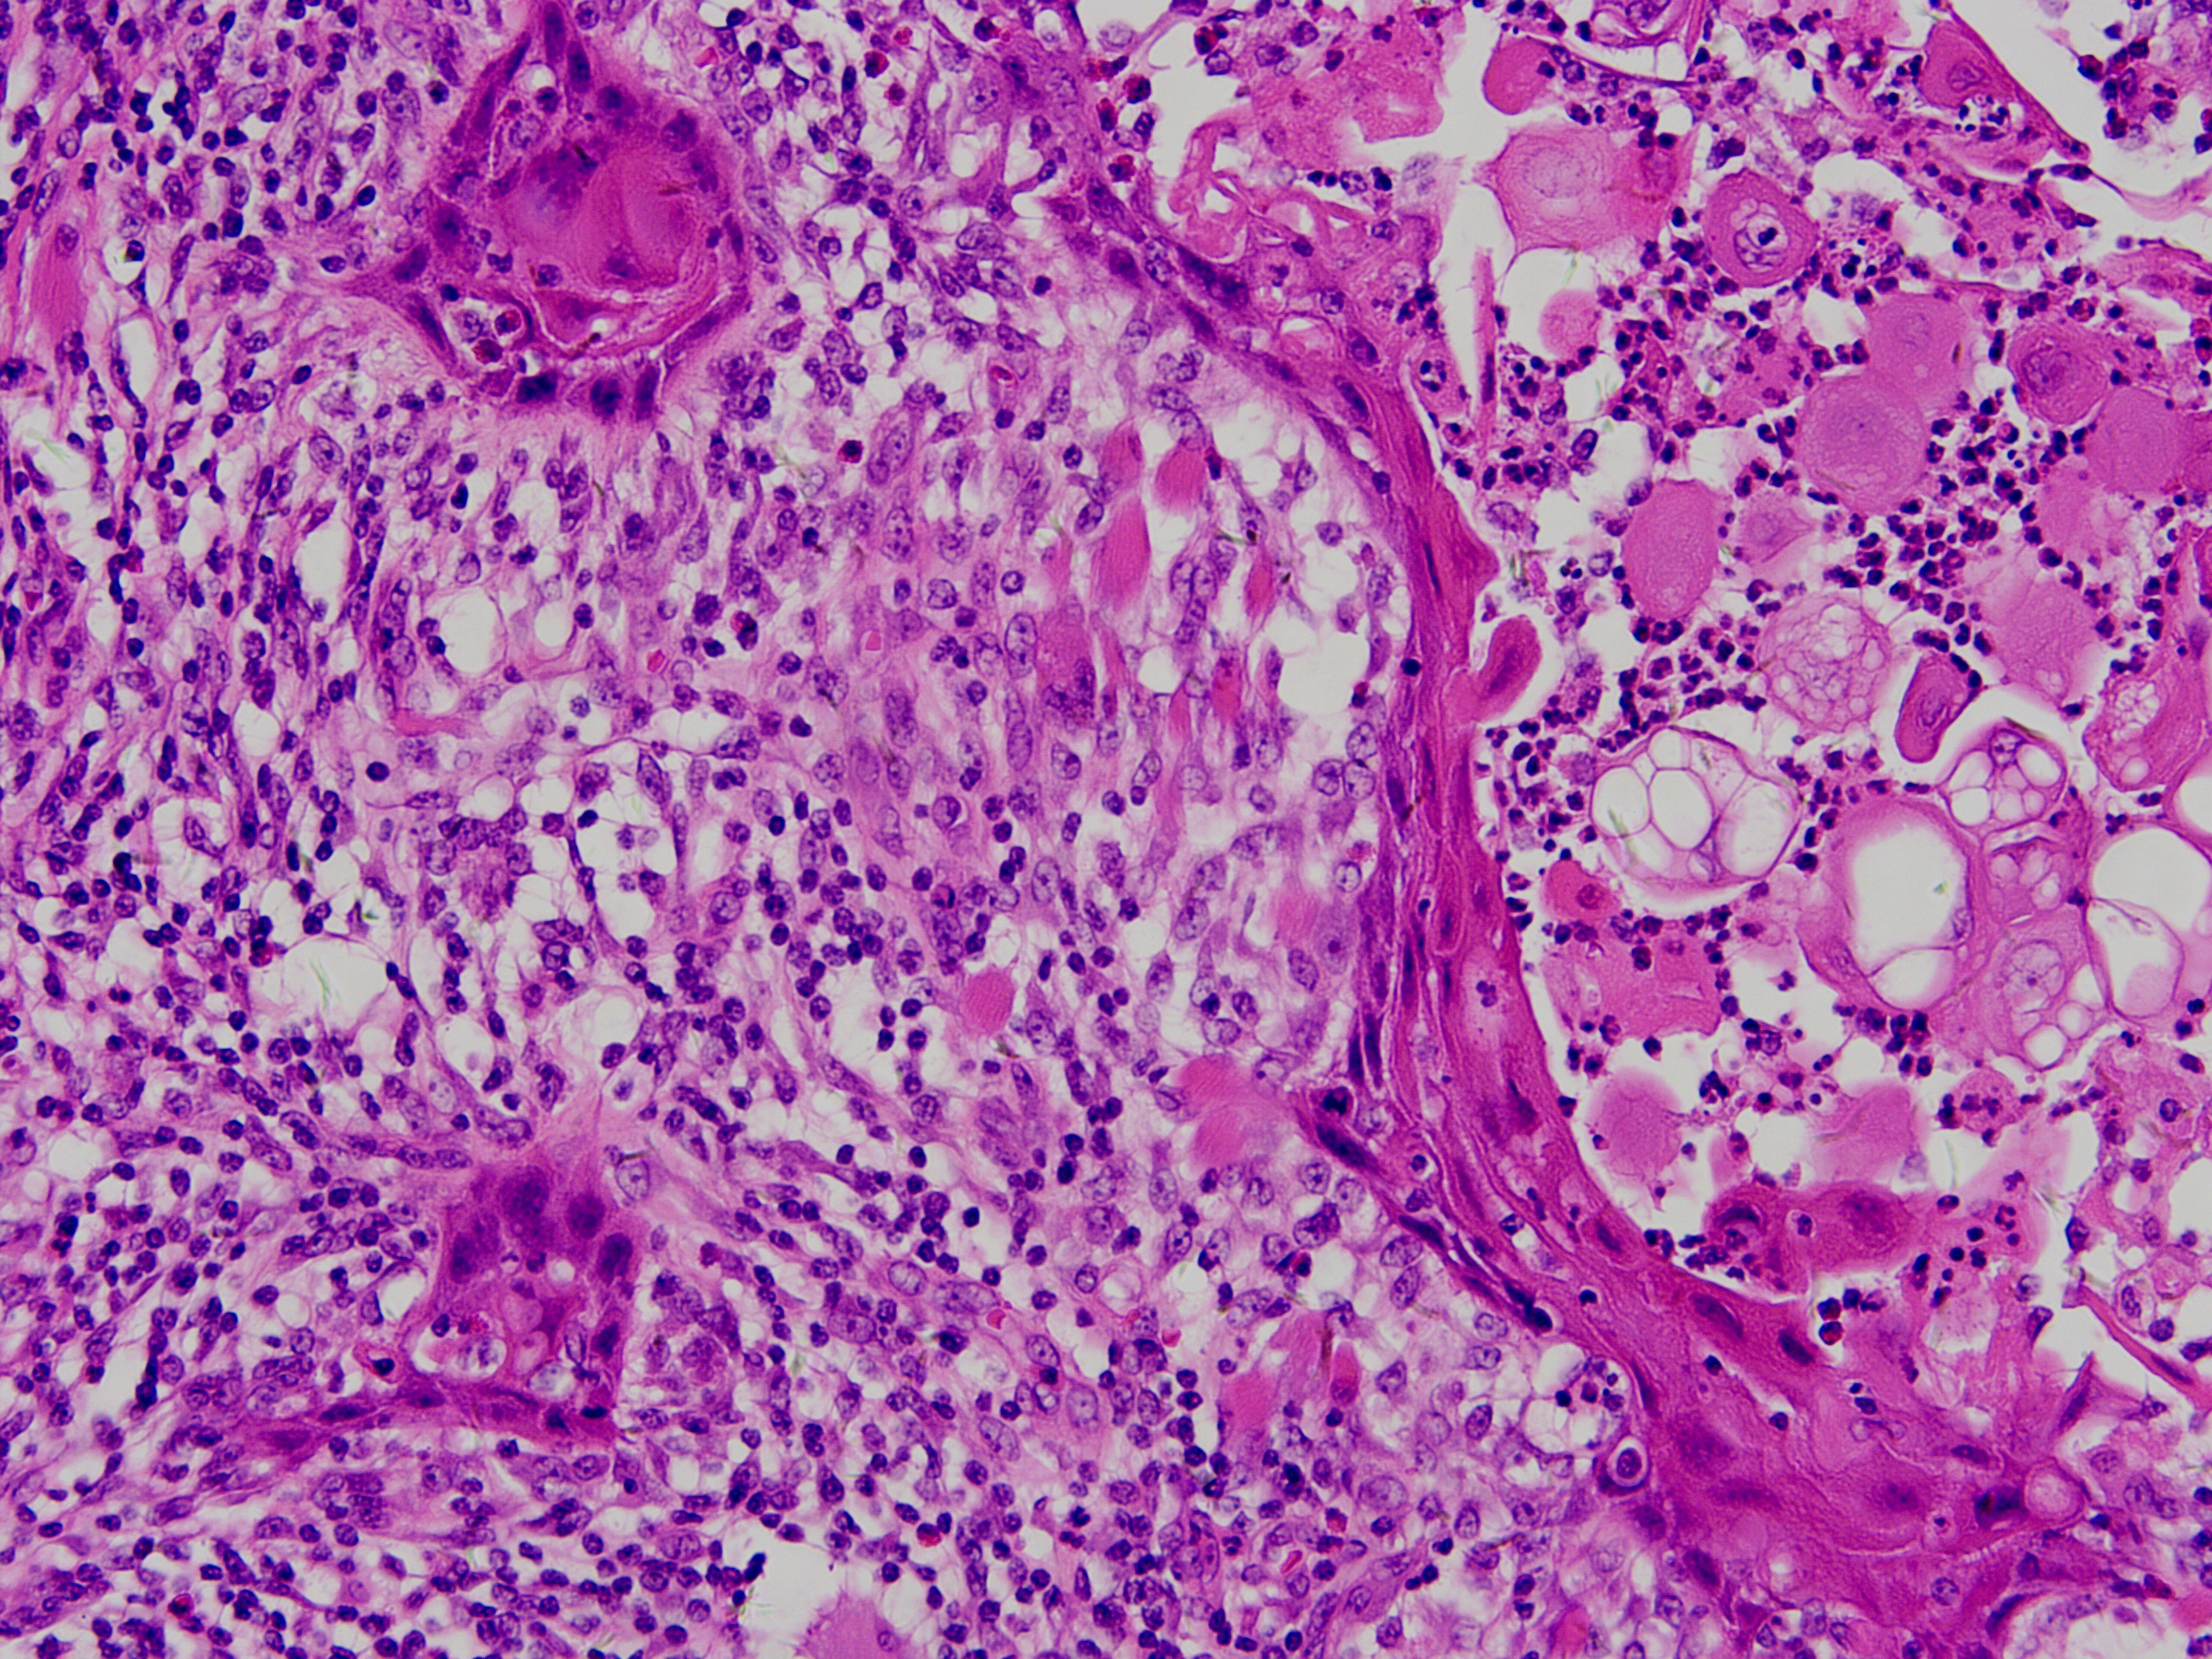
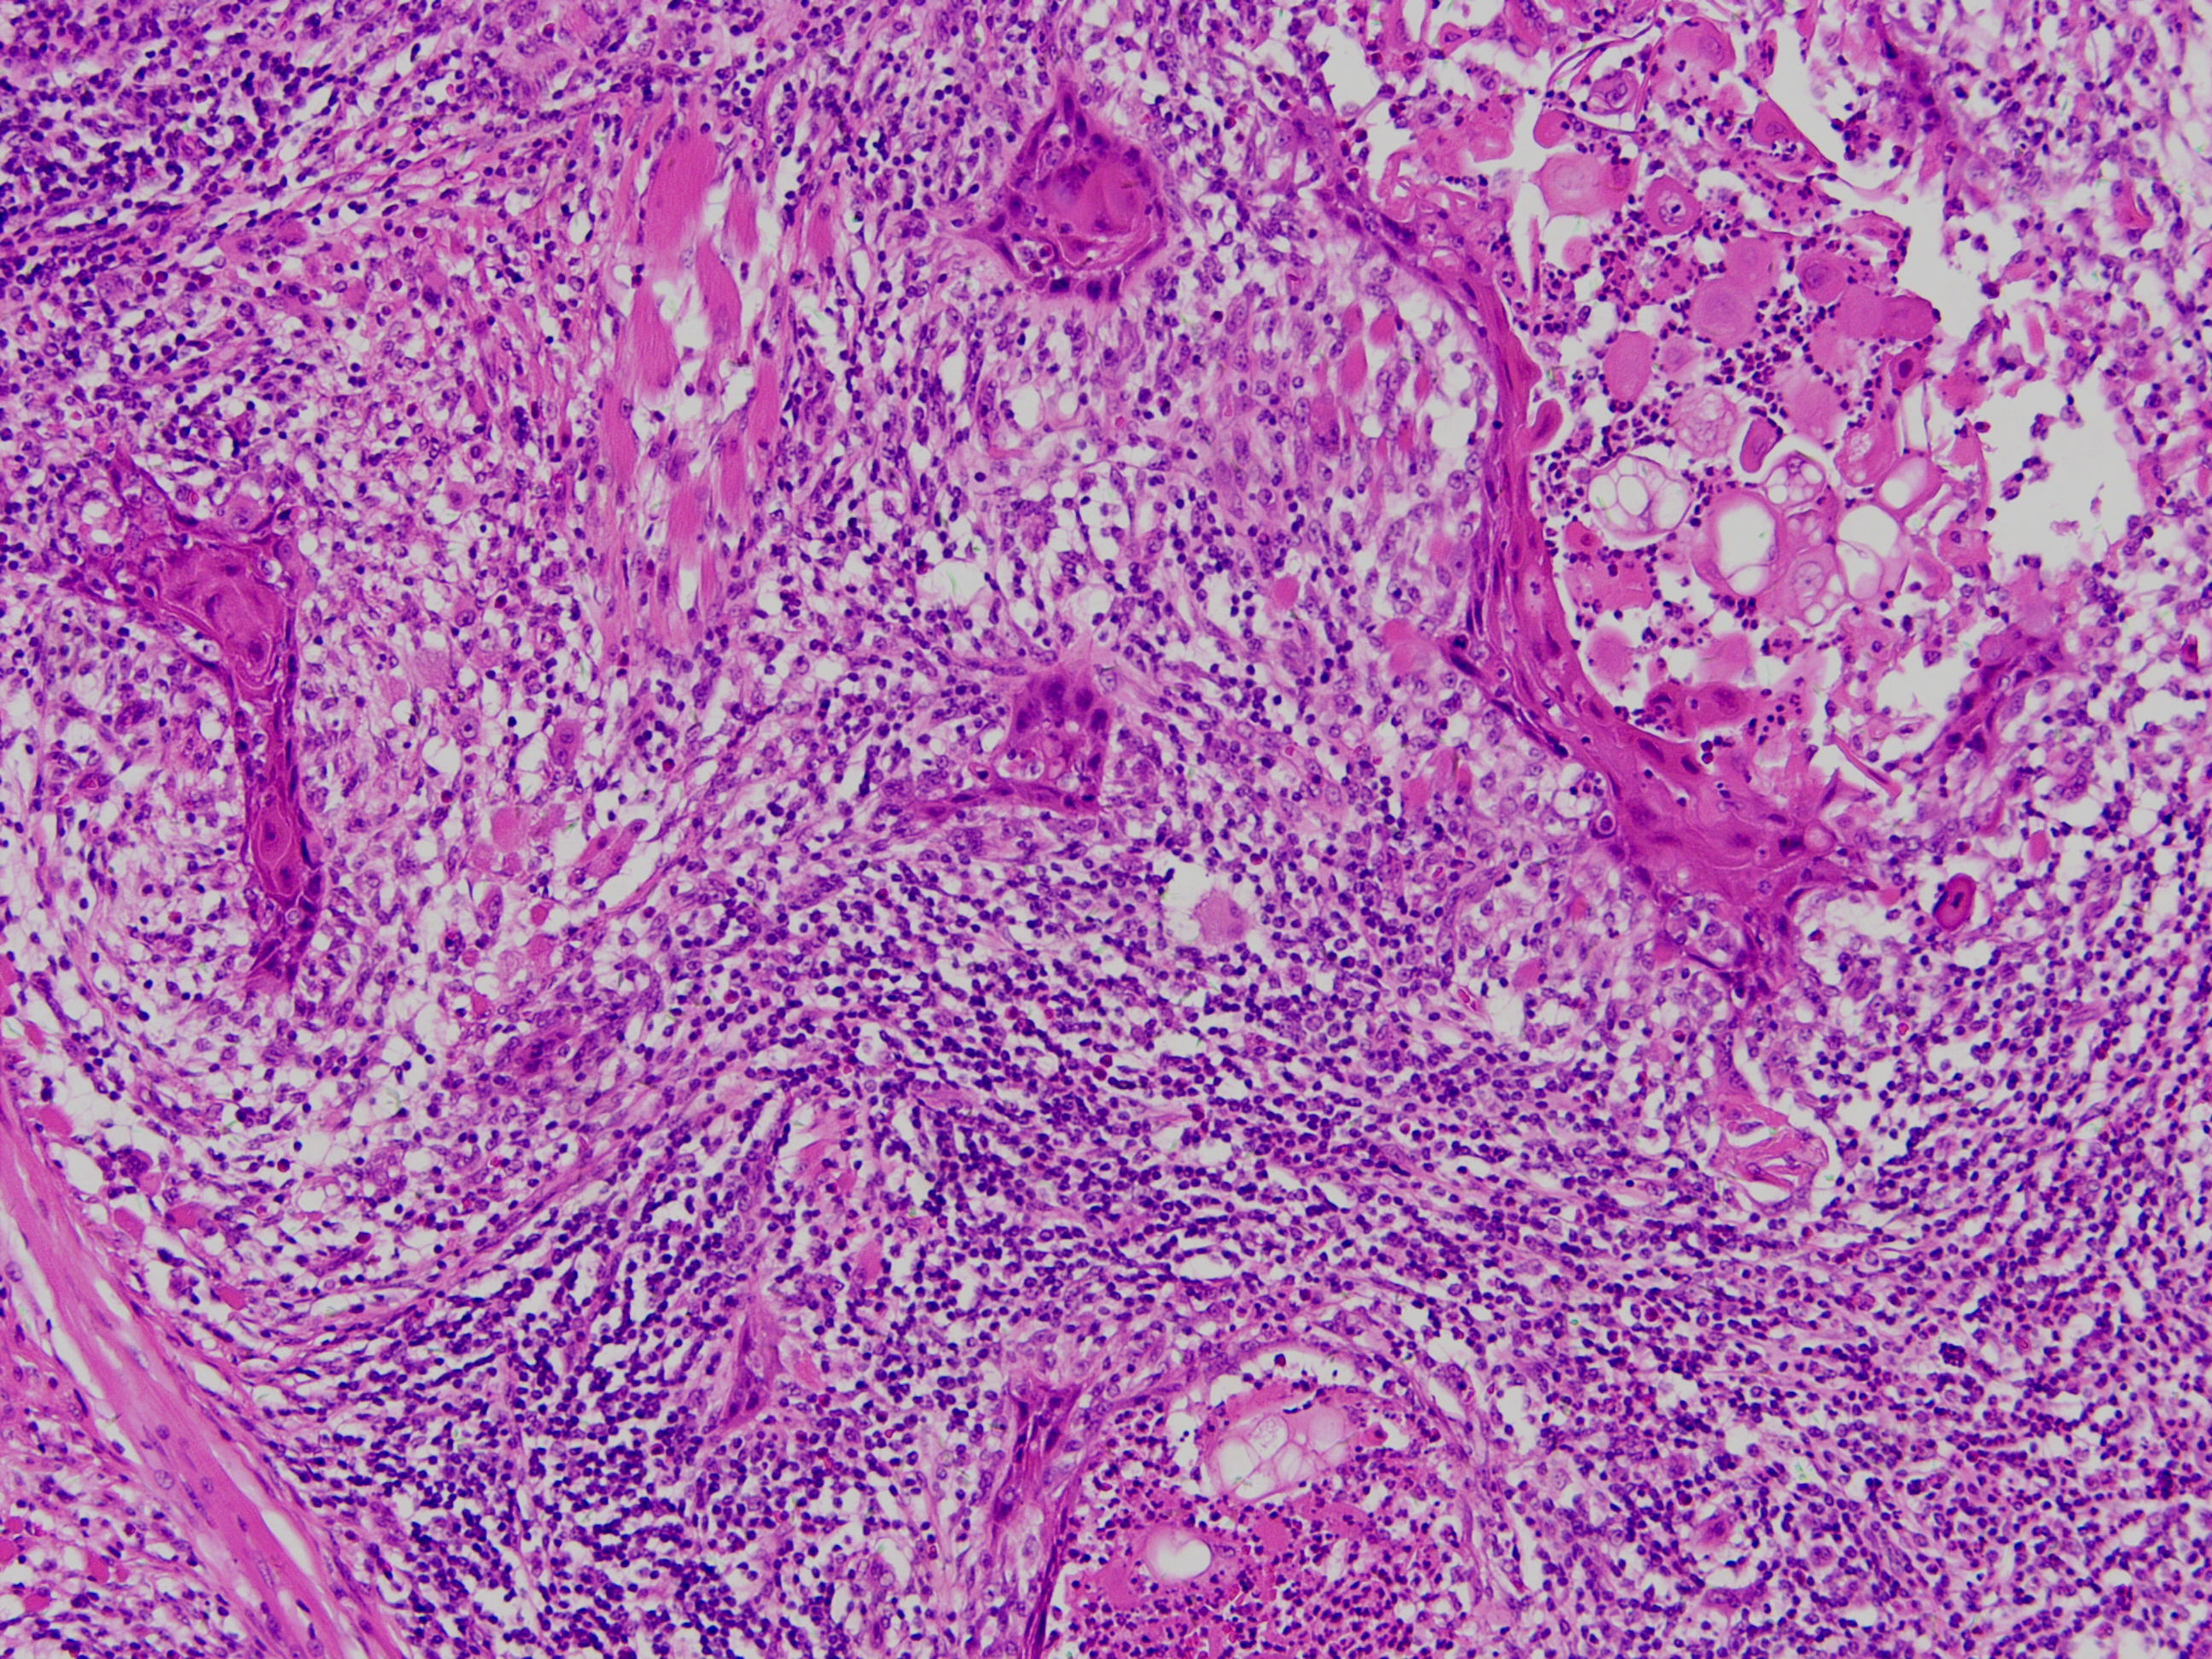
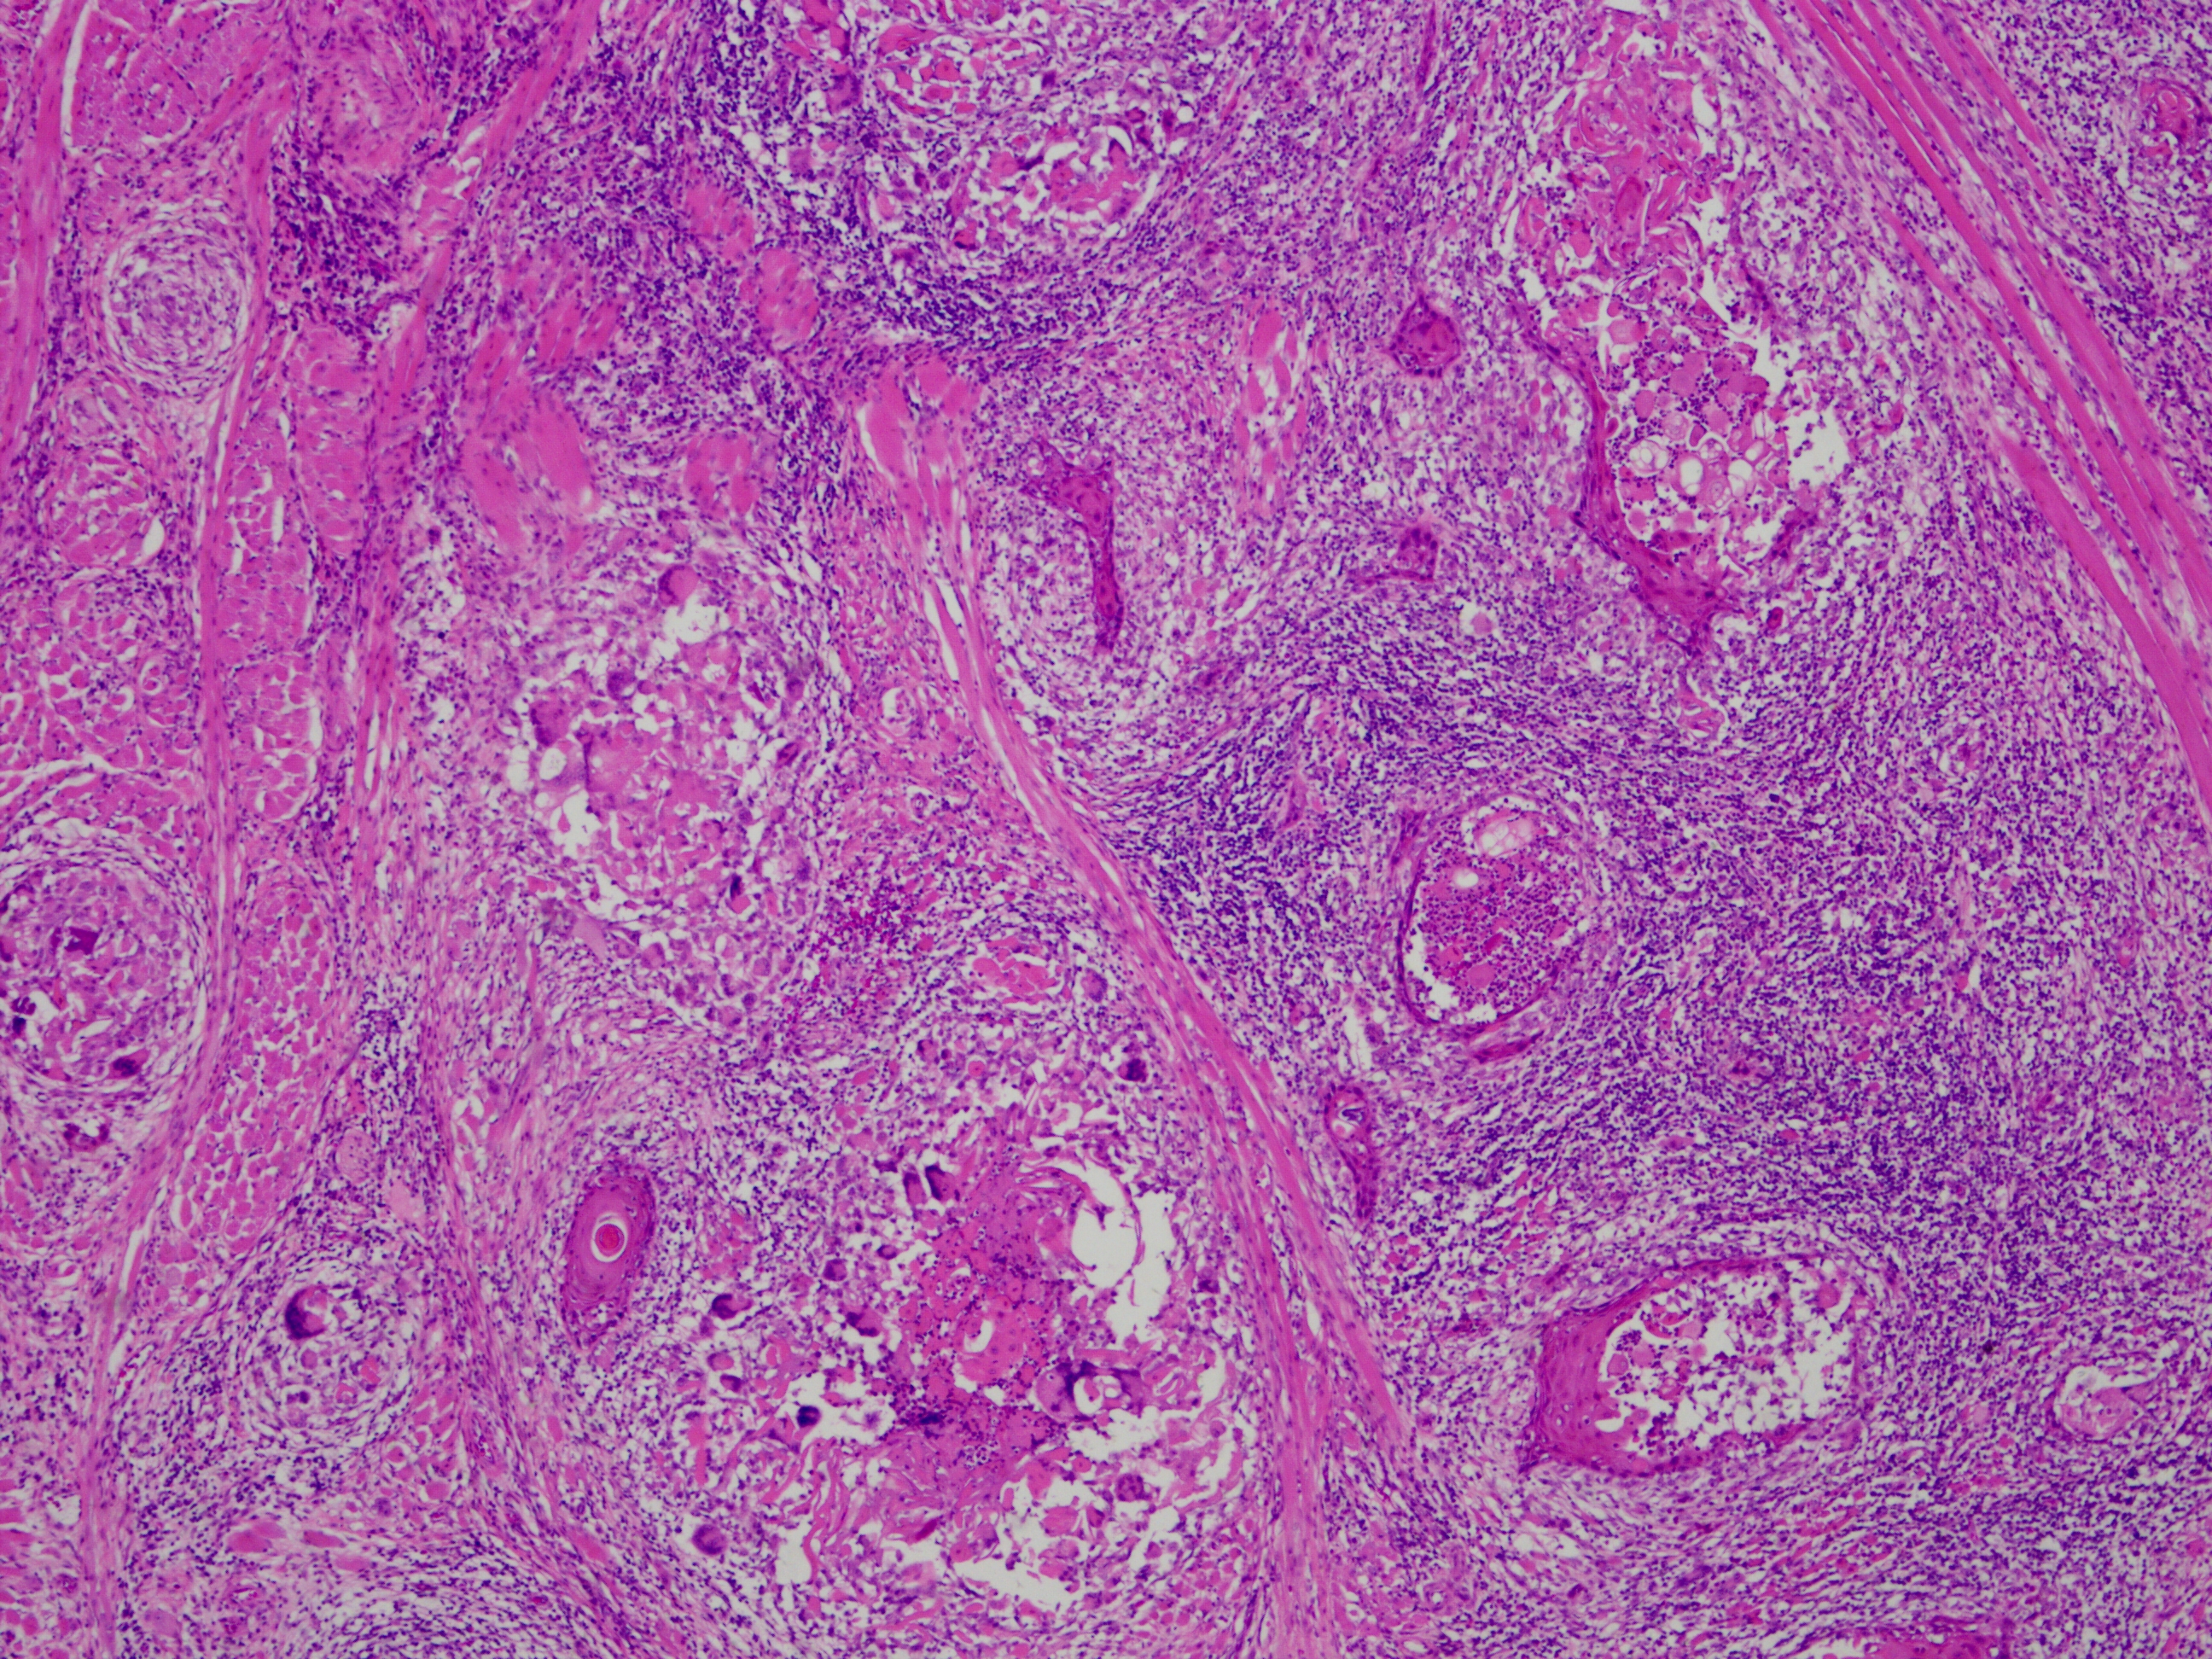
Formalin-fixed, paraffin-embedded tissue from the tongue, stained with H&E; three views of one area from the center of the lesion at original magnifications of x200, x100 and x40, in that order.
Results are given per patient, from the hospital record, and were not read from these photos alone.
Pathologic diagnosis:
Well differentiated oral squamous cell carcinoma.
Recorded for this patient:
The record does not list vascular invasion, perineural invasion or lymph node metastasis. The resection margin was recorded as clear of tumor.